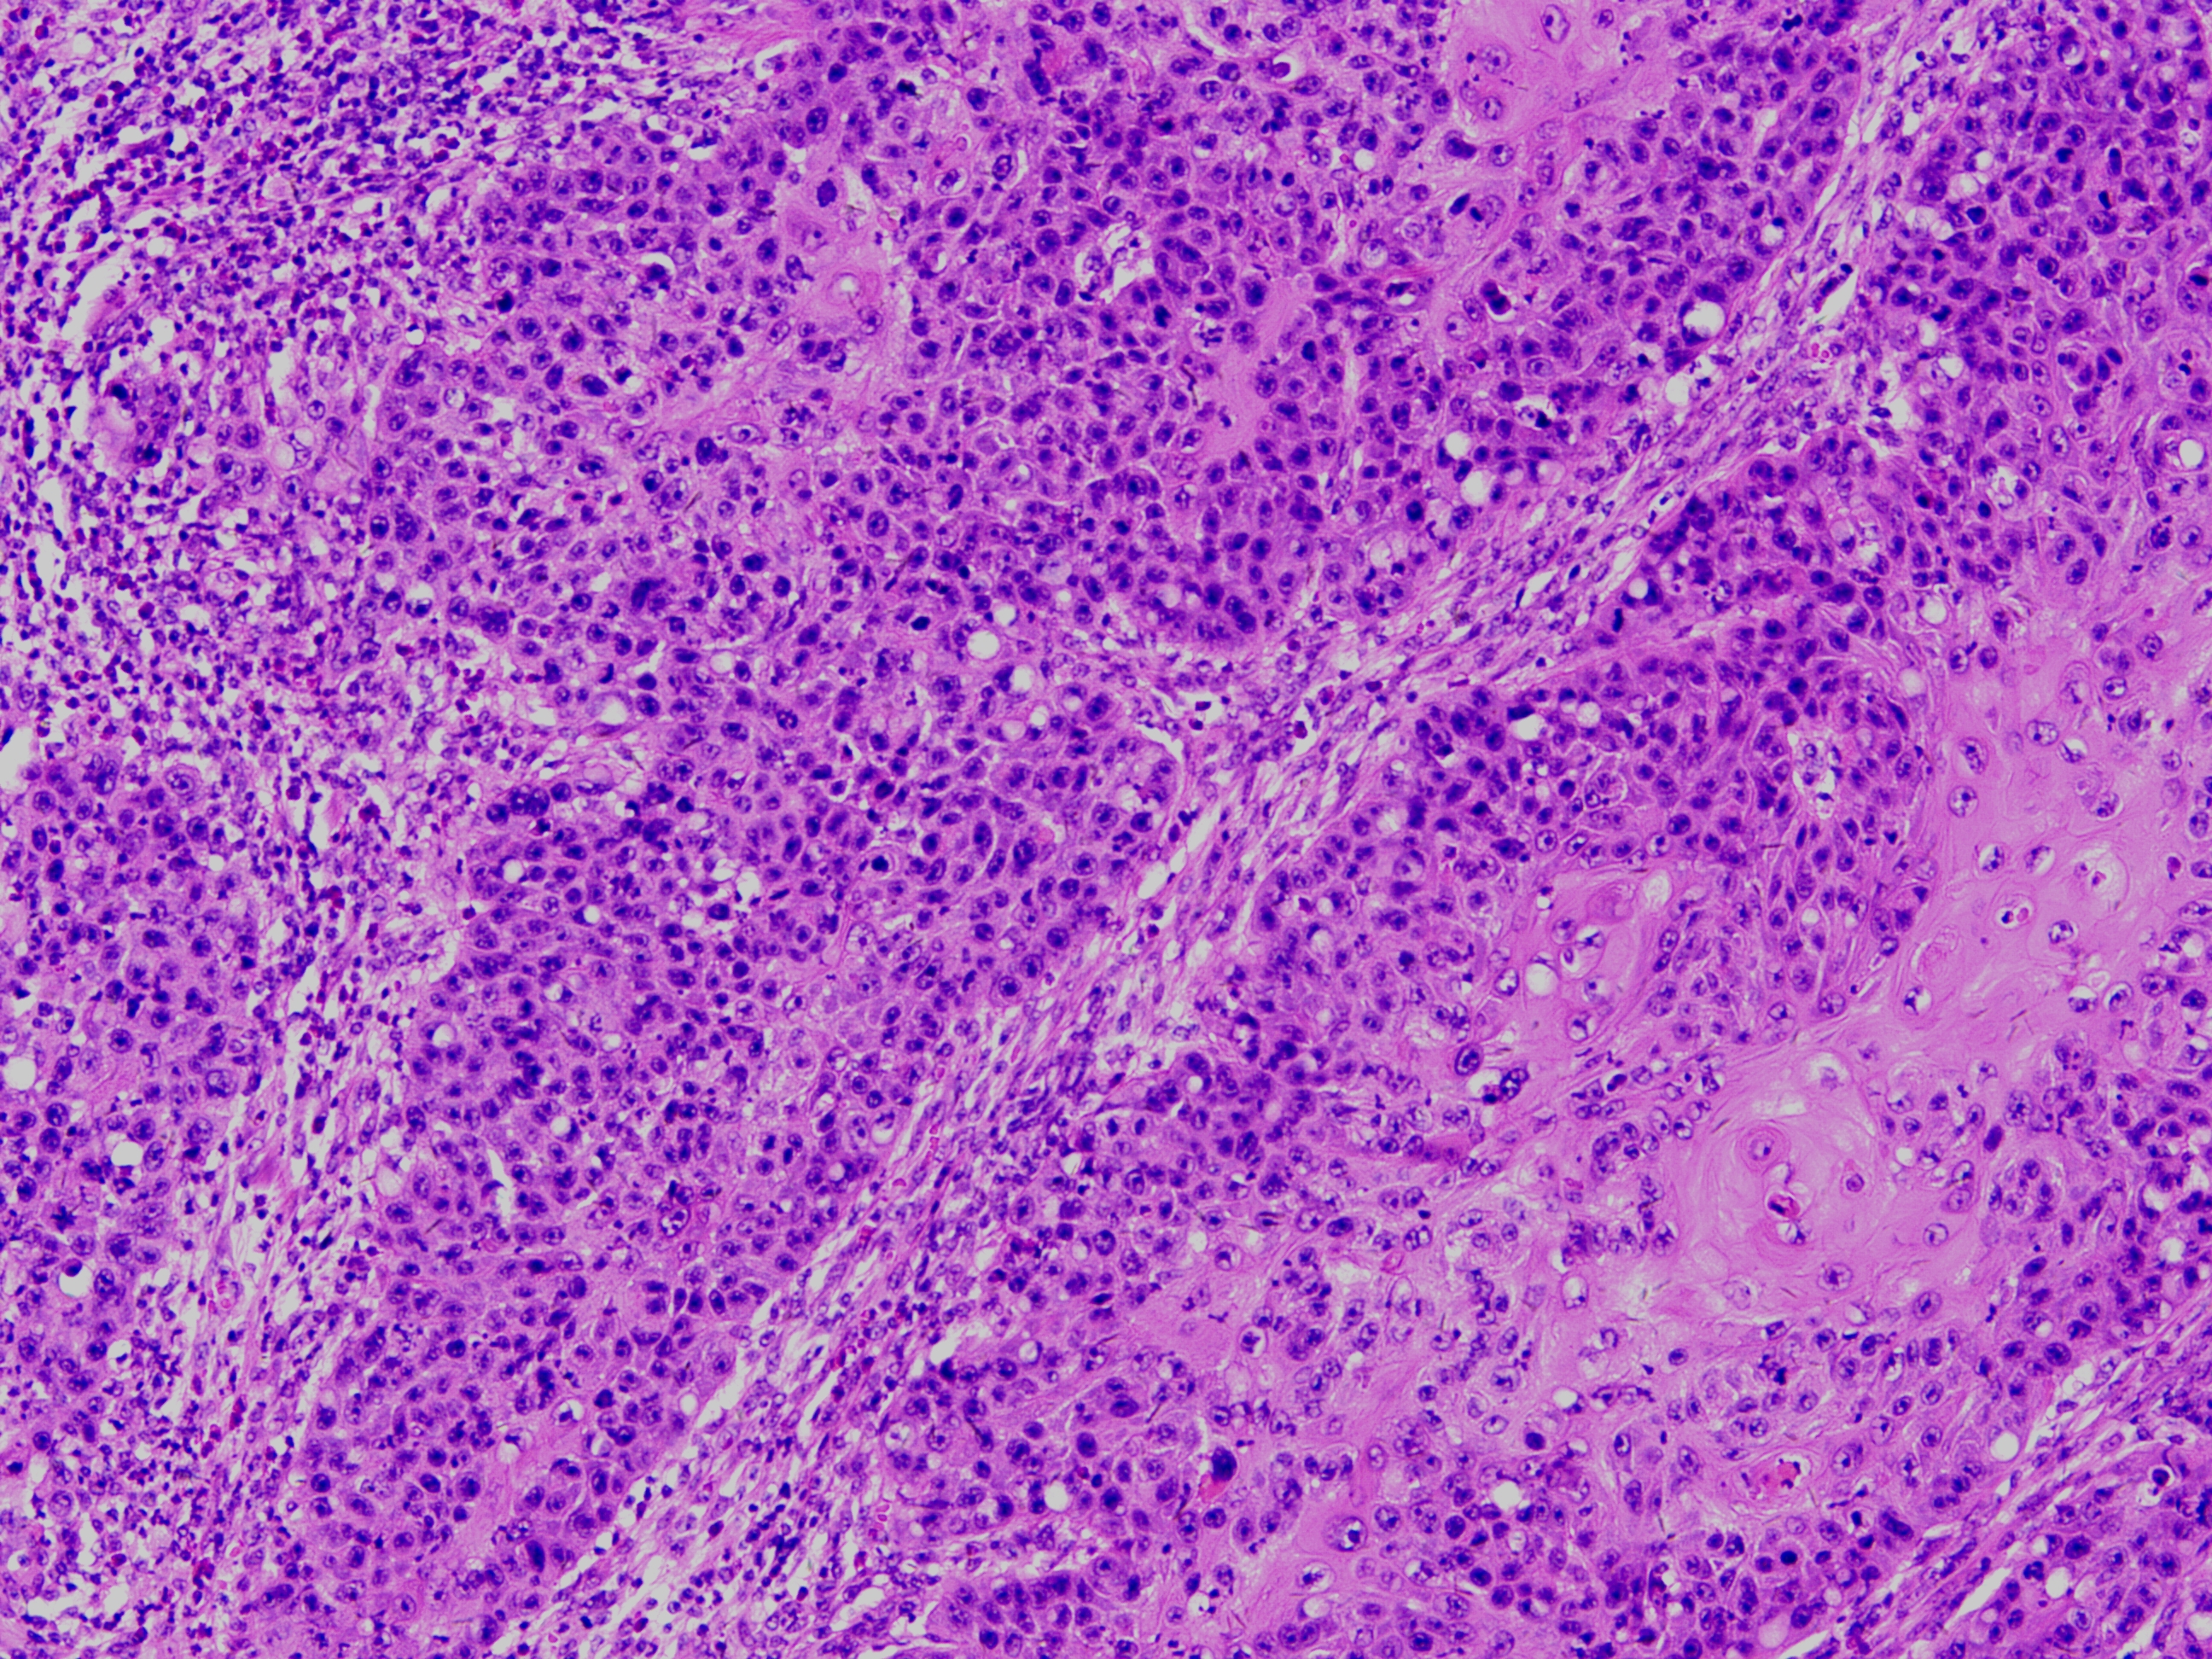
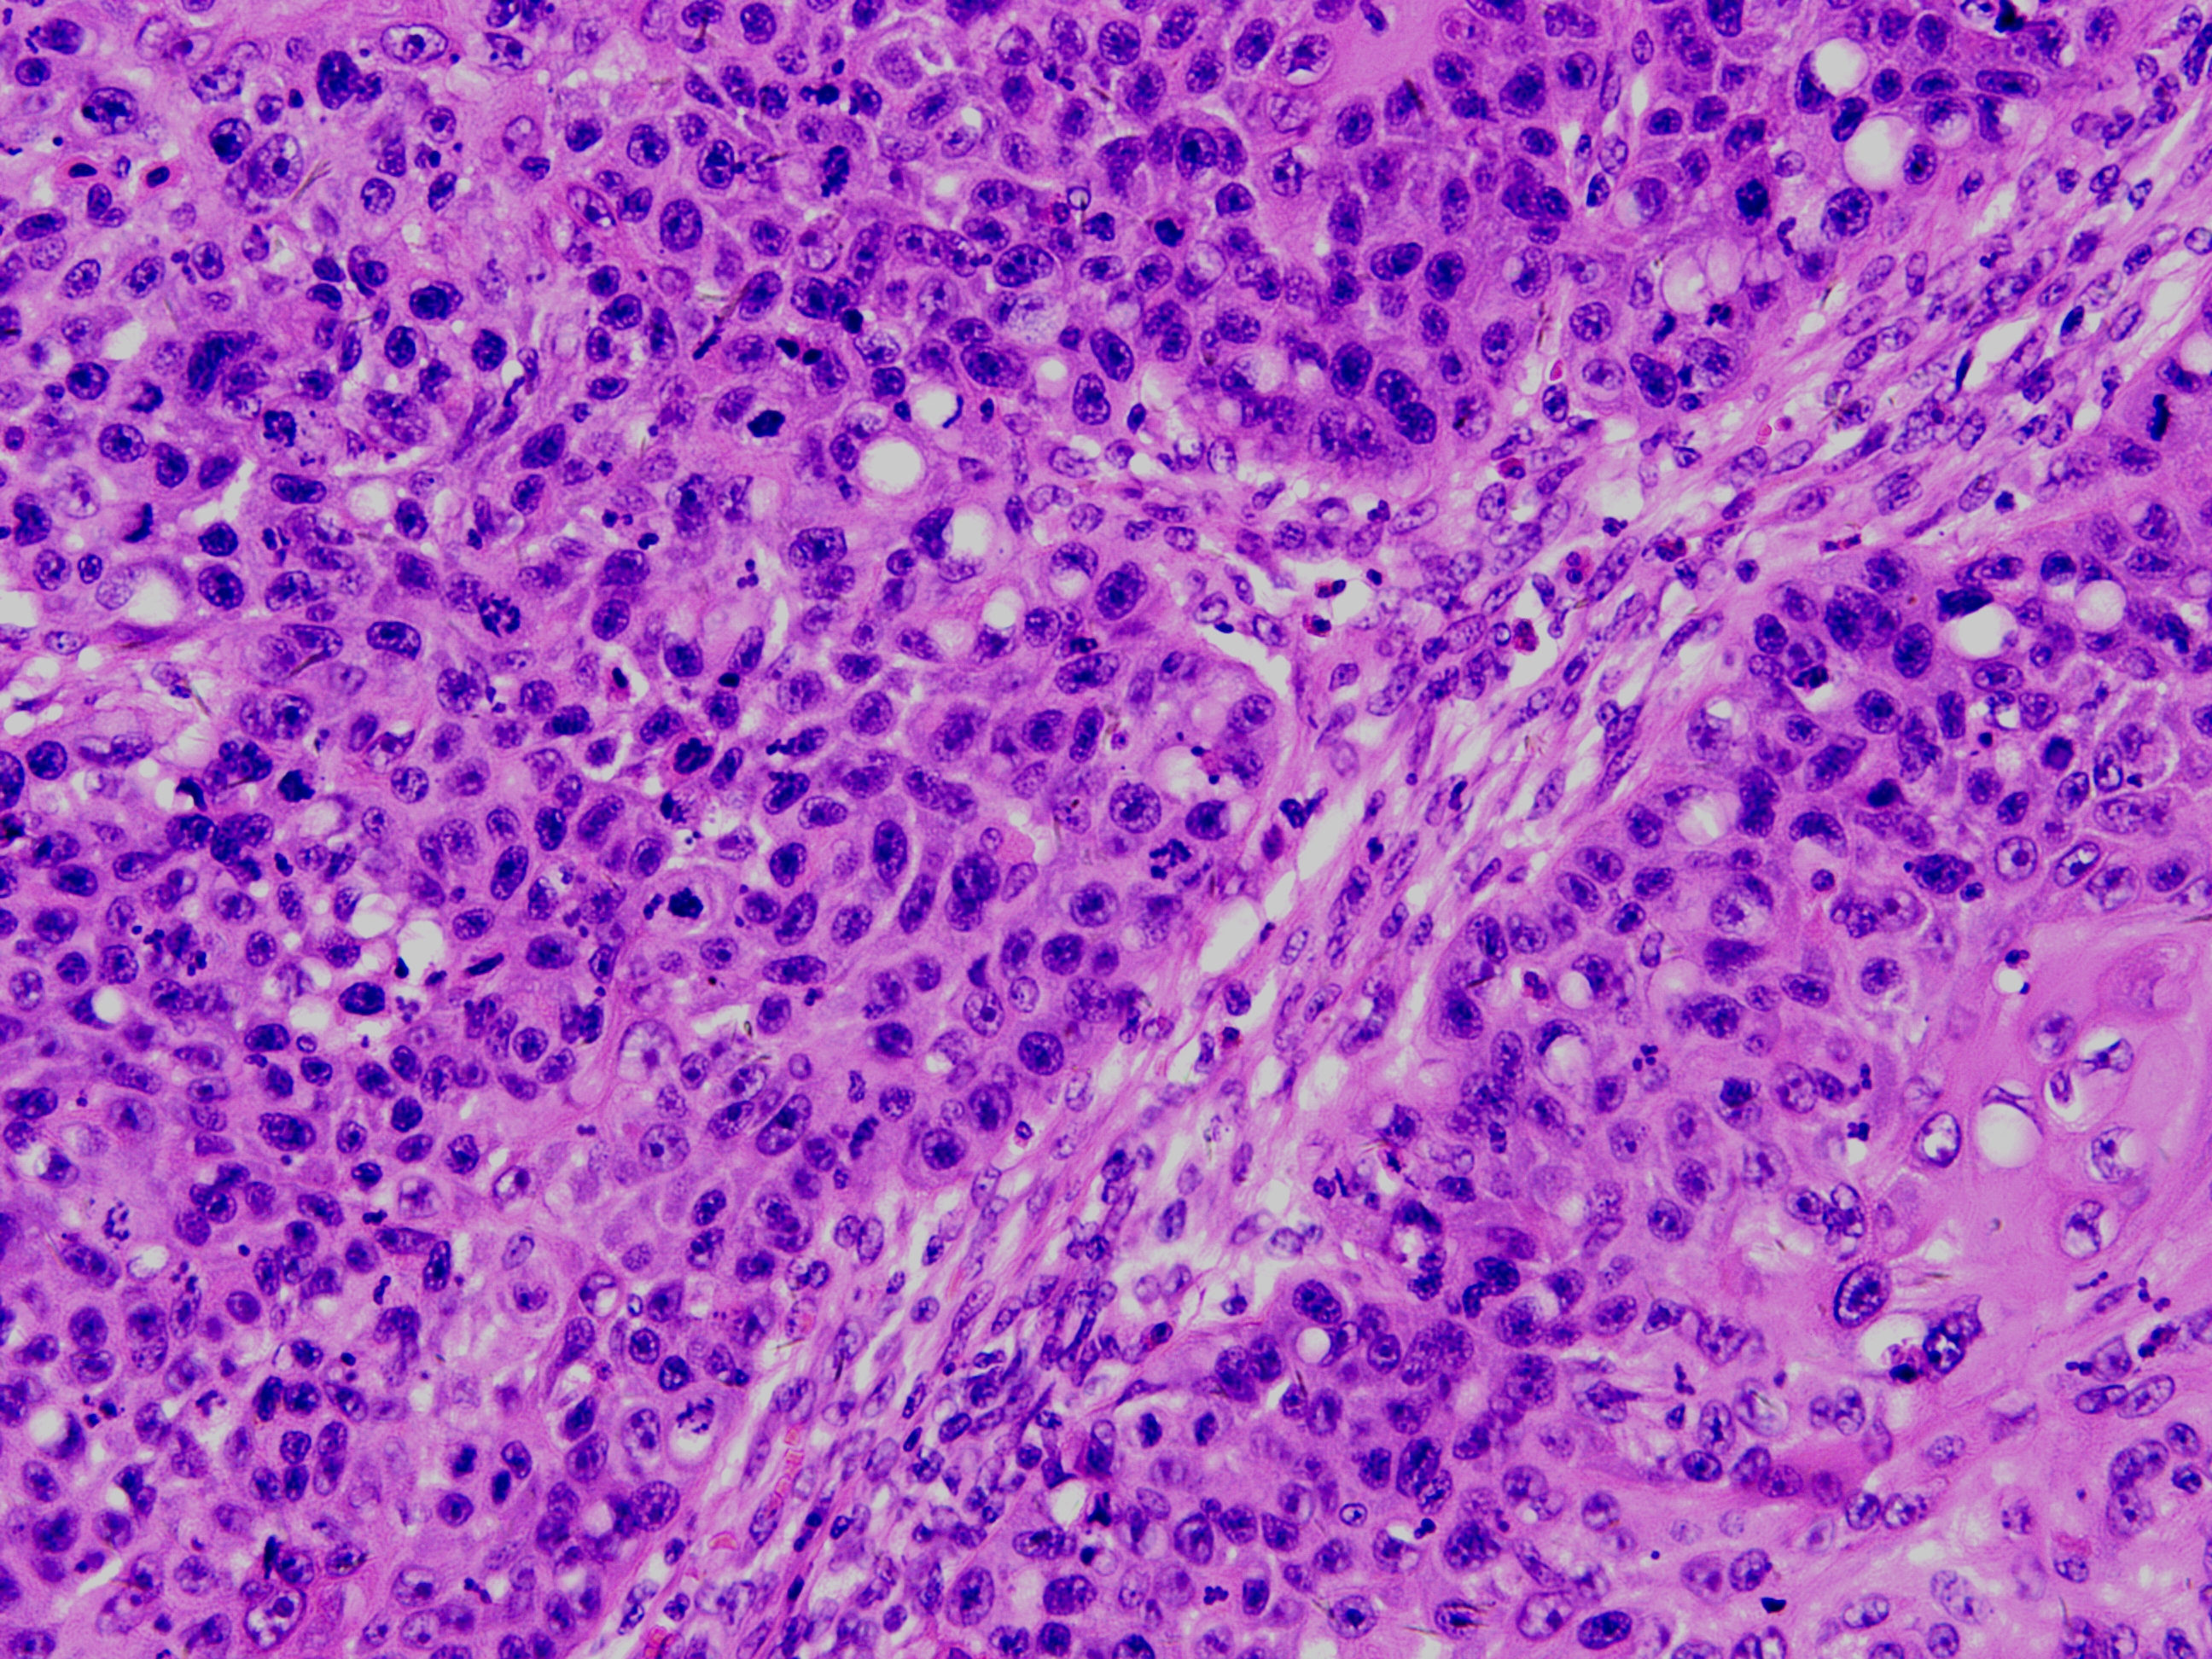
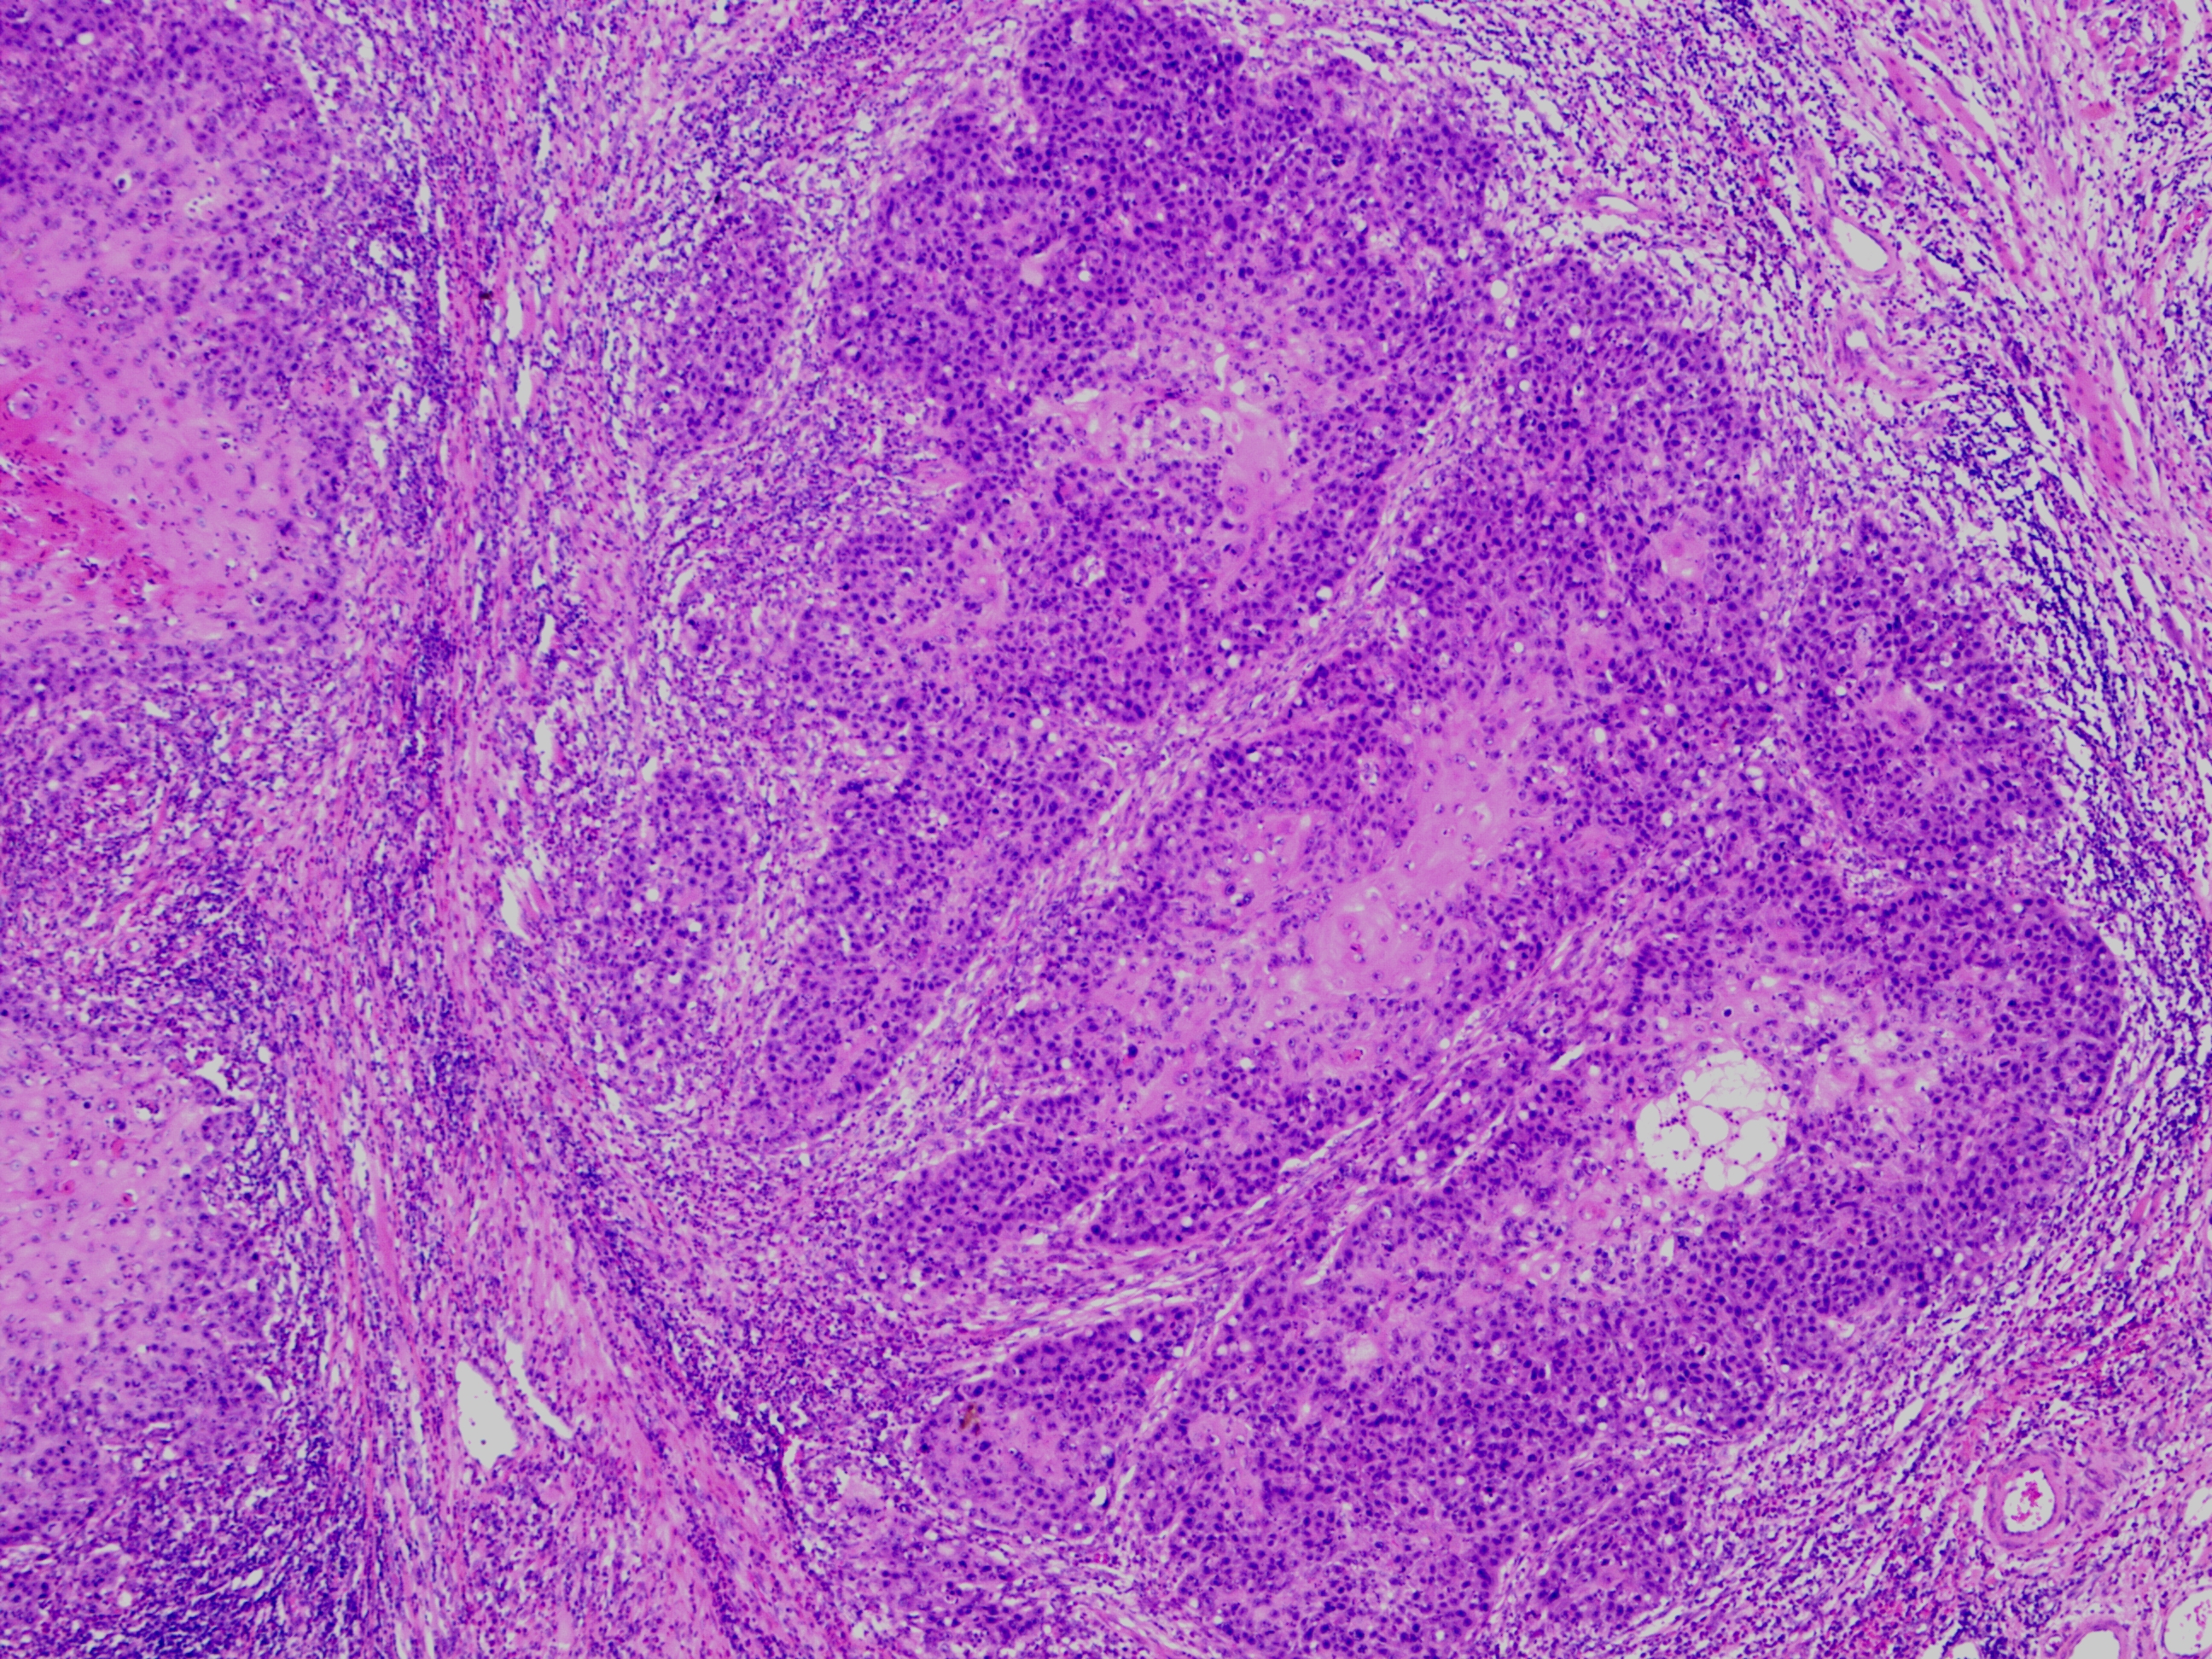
Paraffin section from the tongue, H&E: three views of one area from the core of the tumor at ×100, ×200 and ×40, in that order.
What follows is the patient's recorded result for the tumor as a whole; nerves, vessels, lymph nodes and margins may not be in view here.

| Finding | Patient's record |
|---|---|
| Diagnosis | oral squamous cell carcinoma |
| Histologic grade | moderately differentiated |
| Perineural invasion | recorded |
| Vascular invasion | not recorded |
| Regional lymph node metastasis | not recorded |
| Resection margin | clear of tumor |